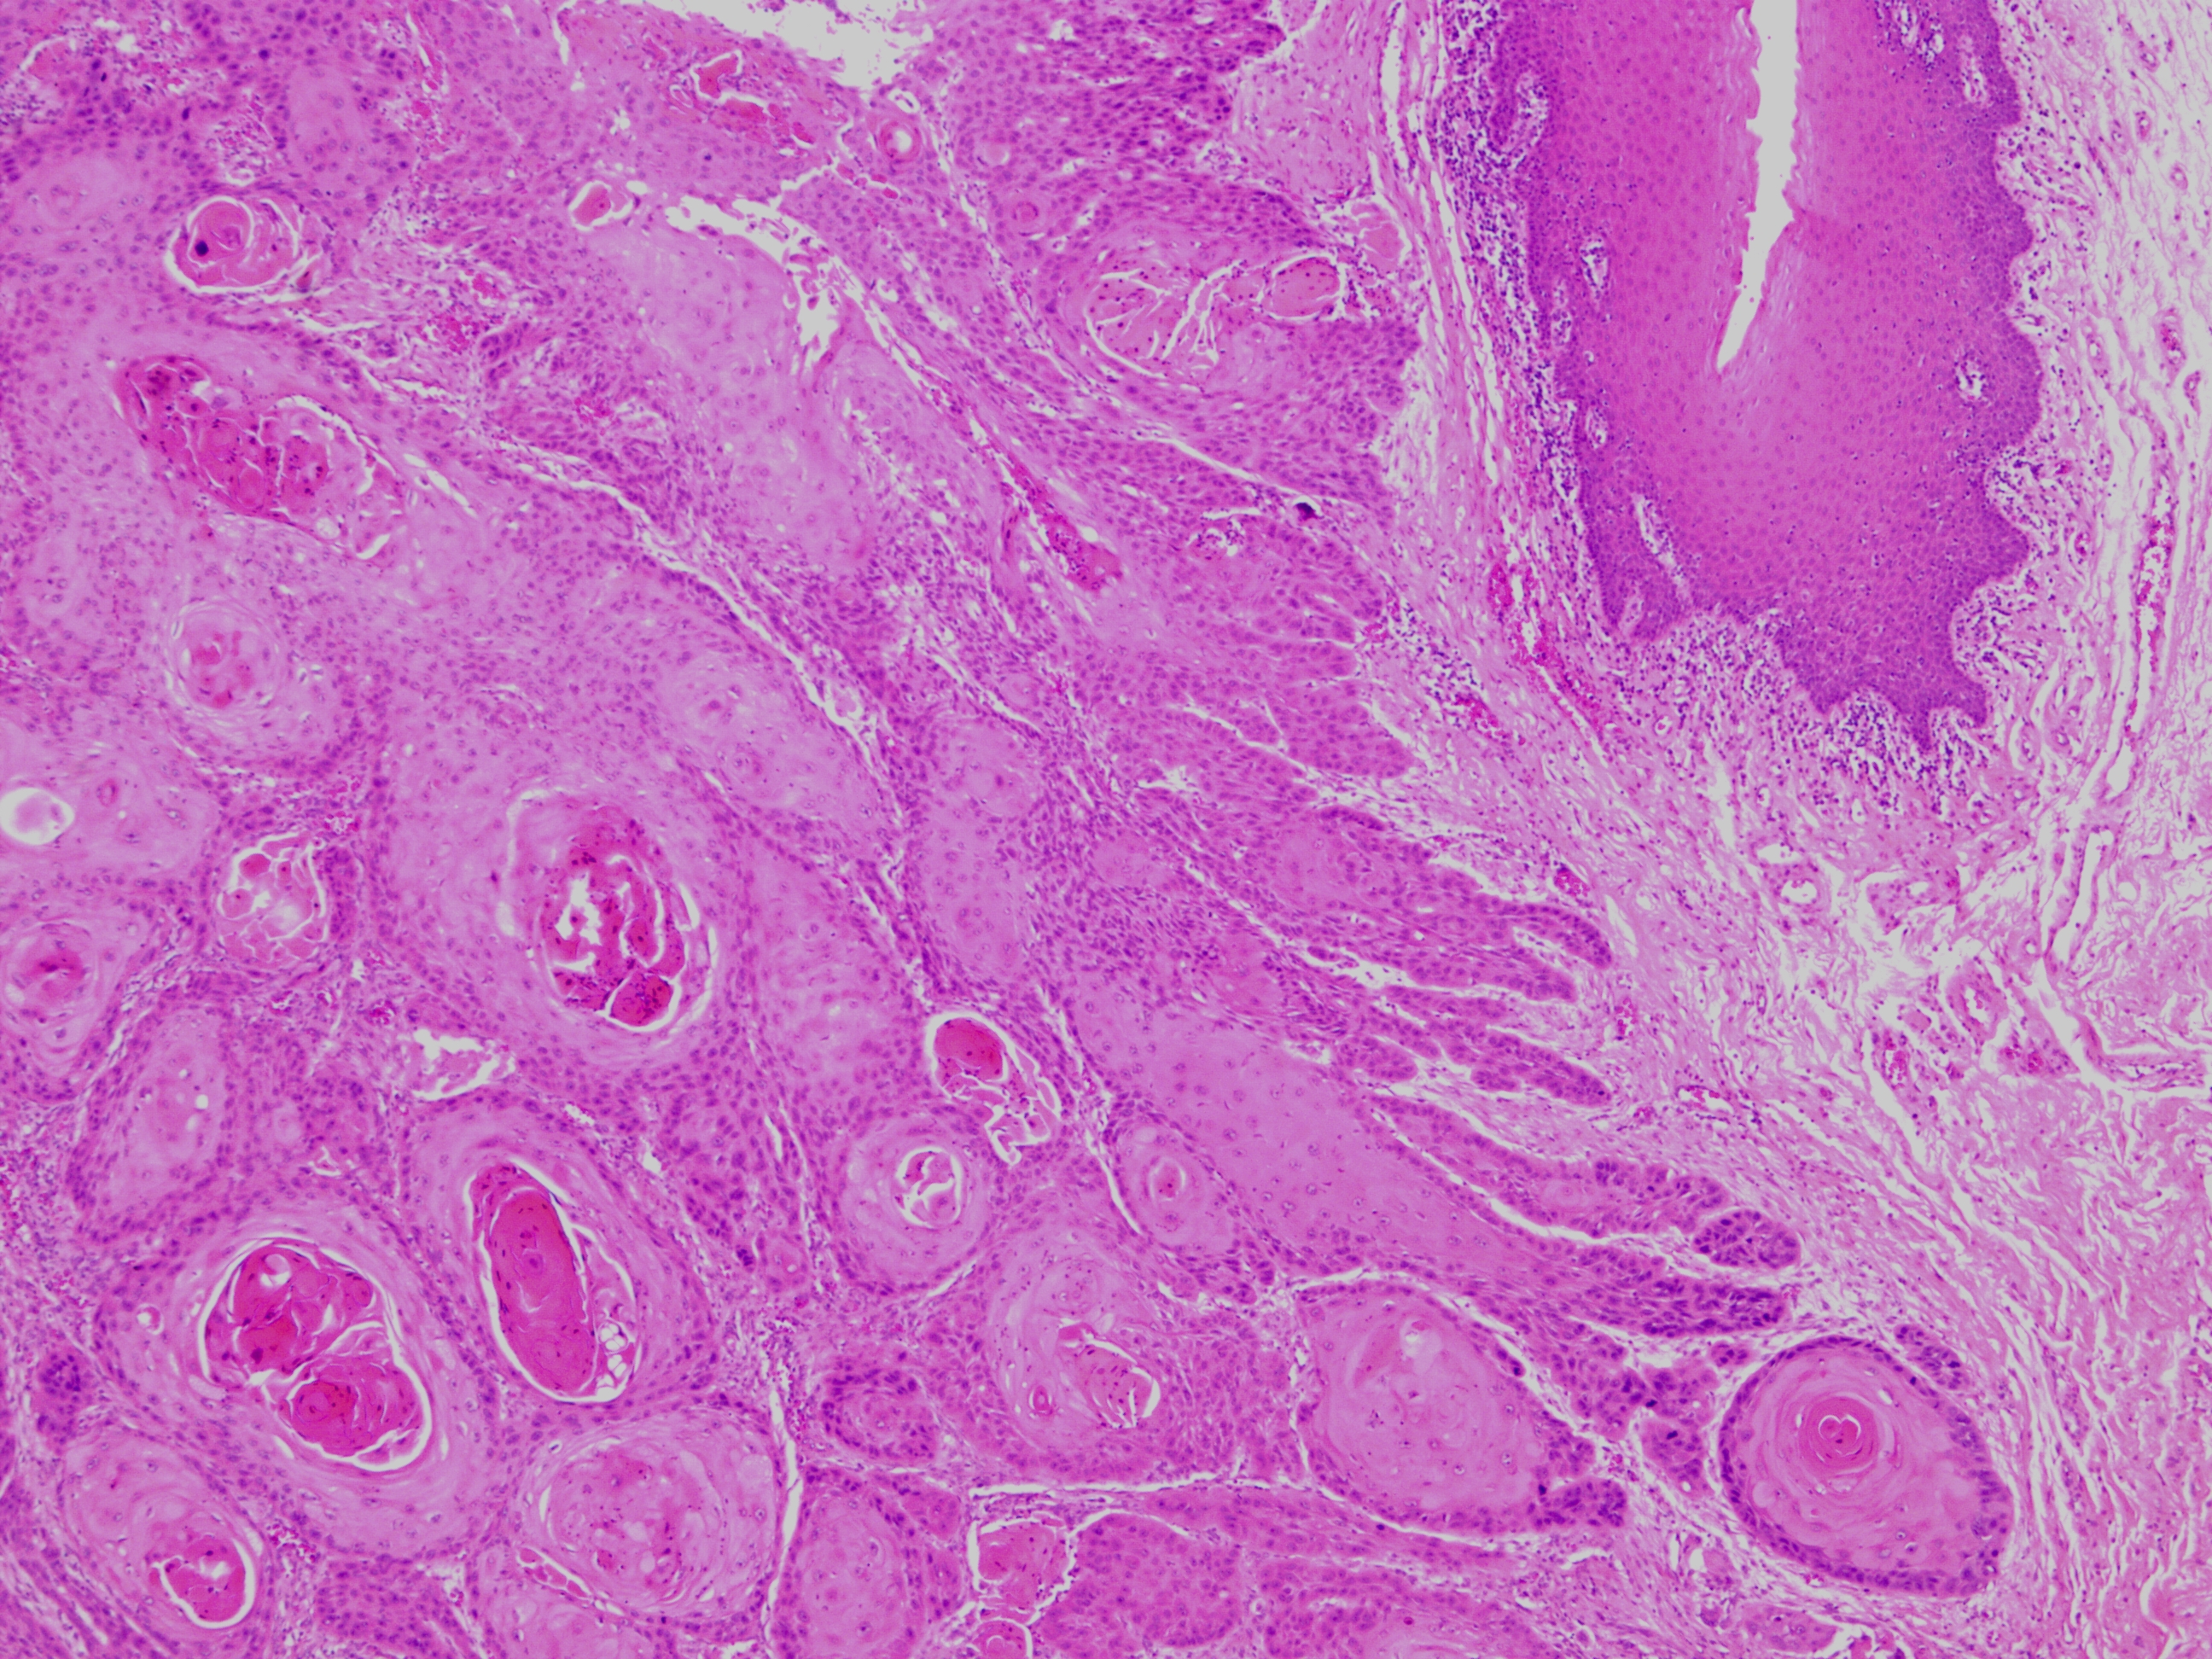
(H&E, original magnification x40)
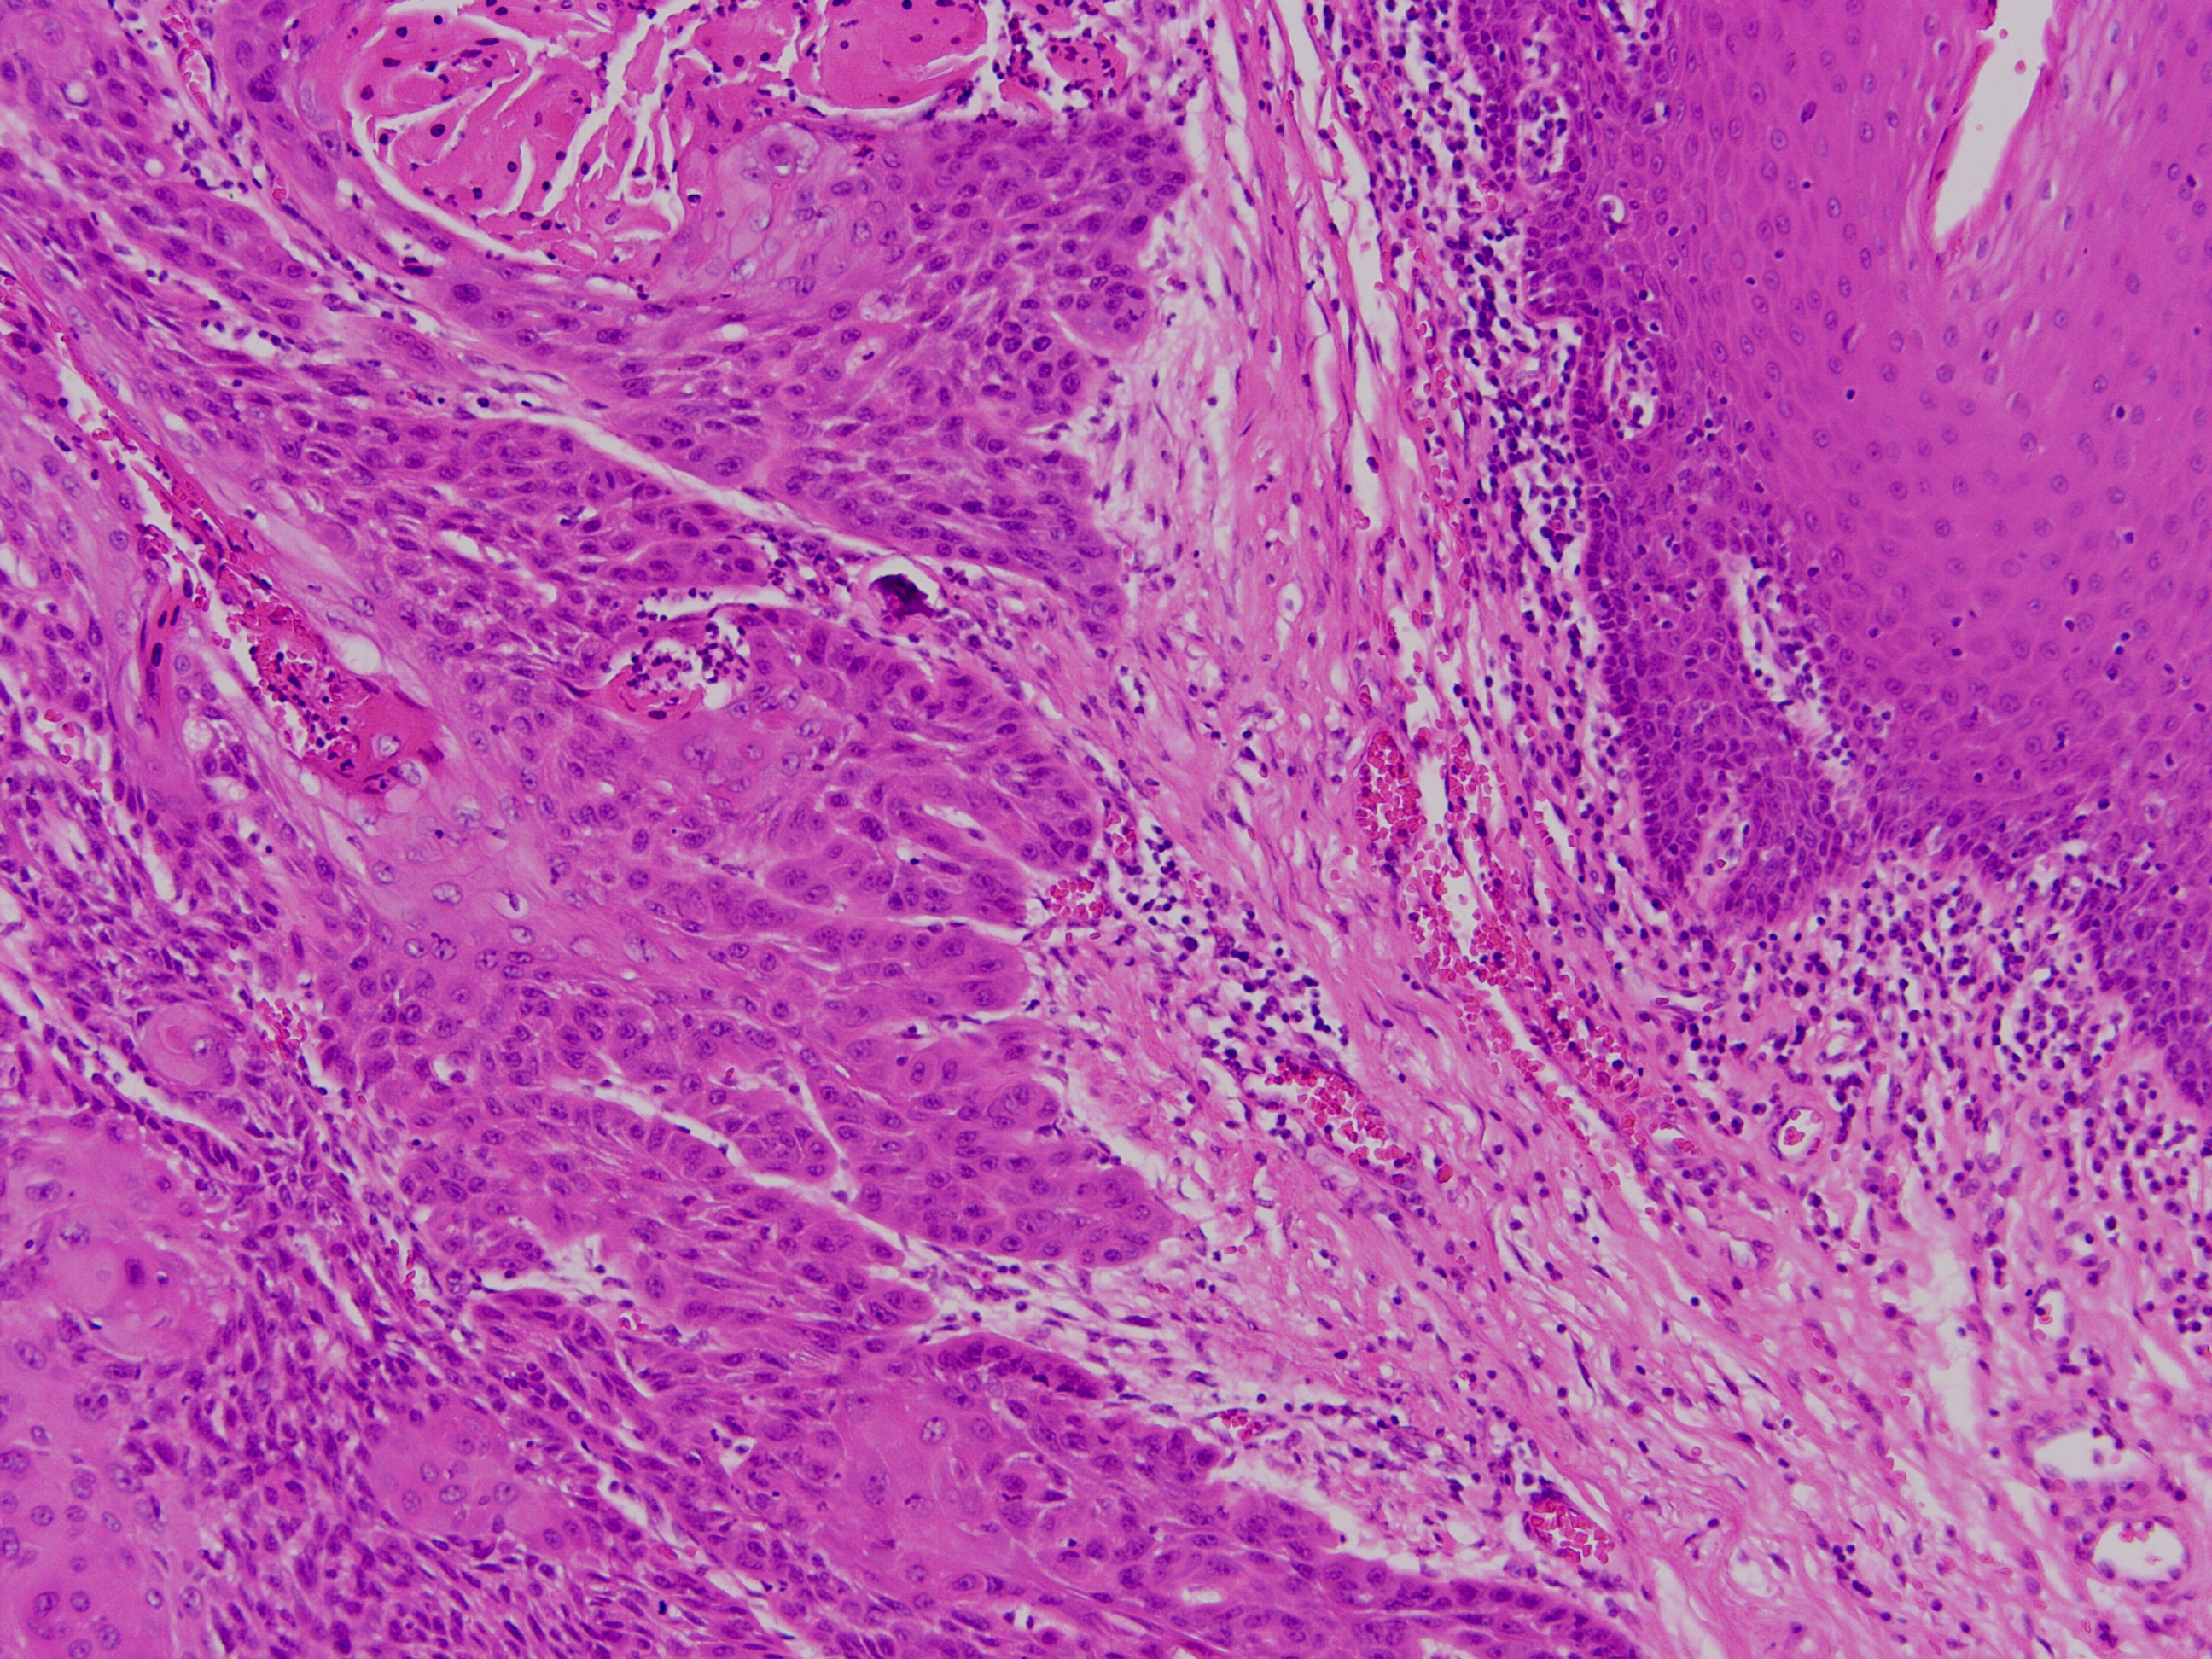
(H&E, original magnification x100)
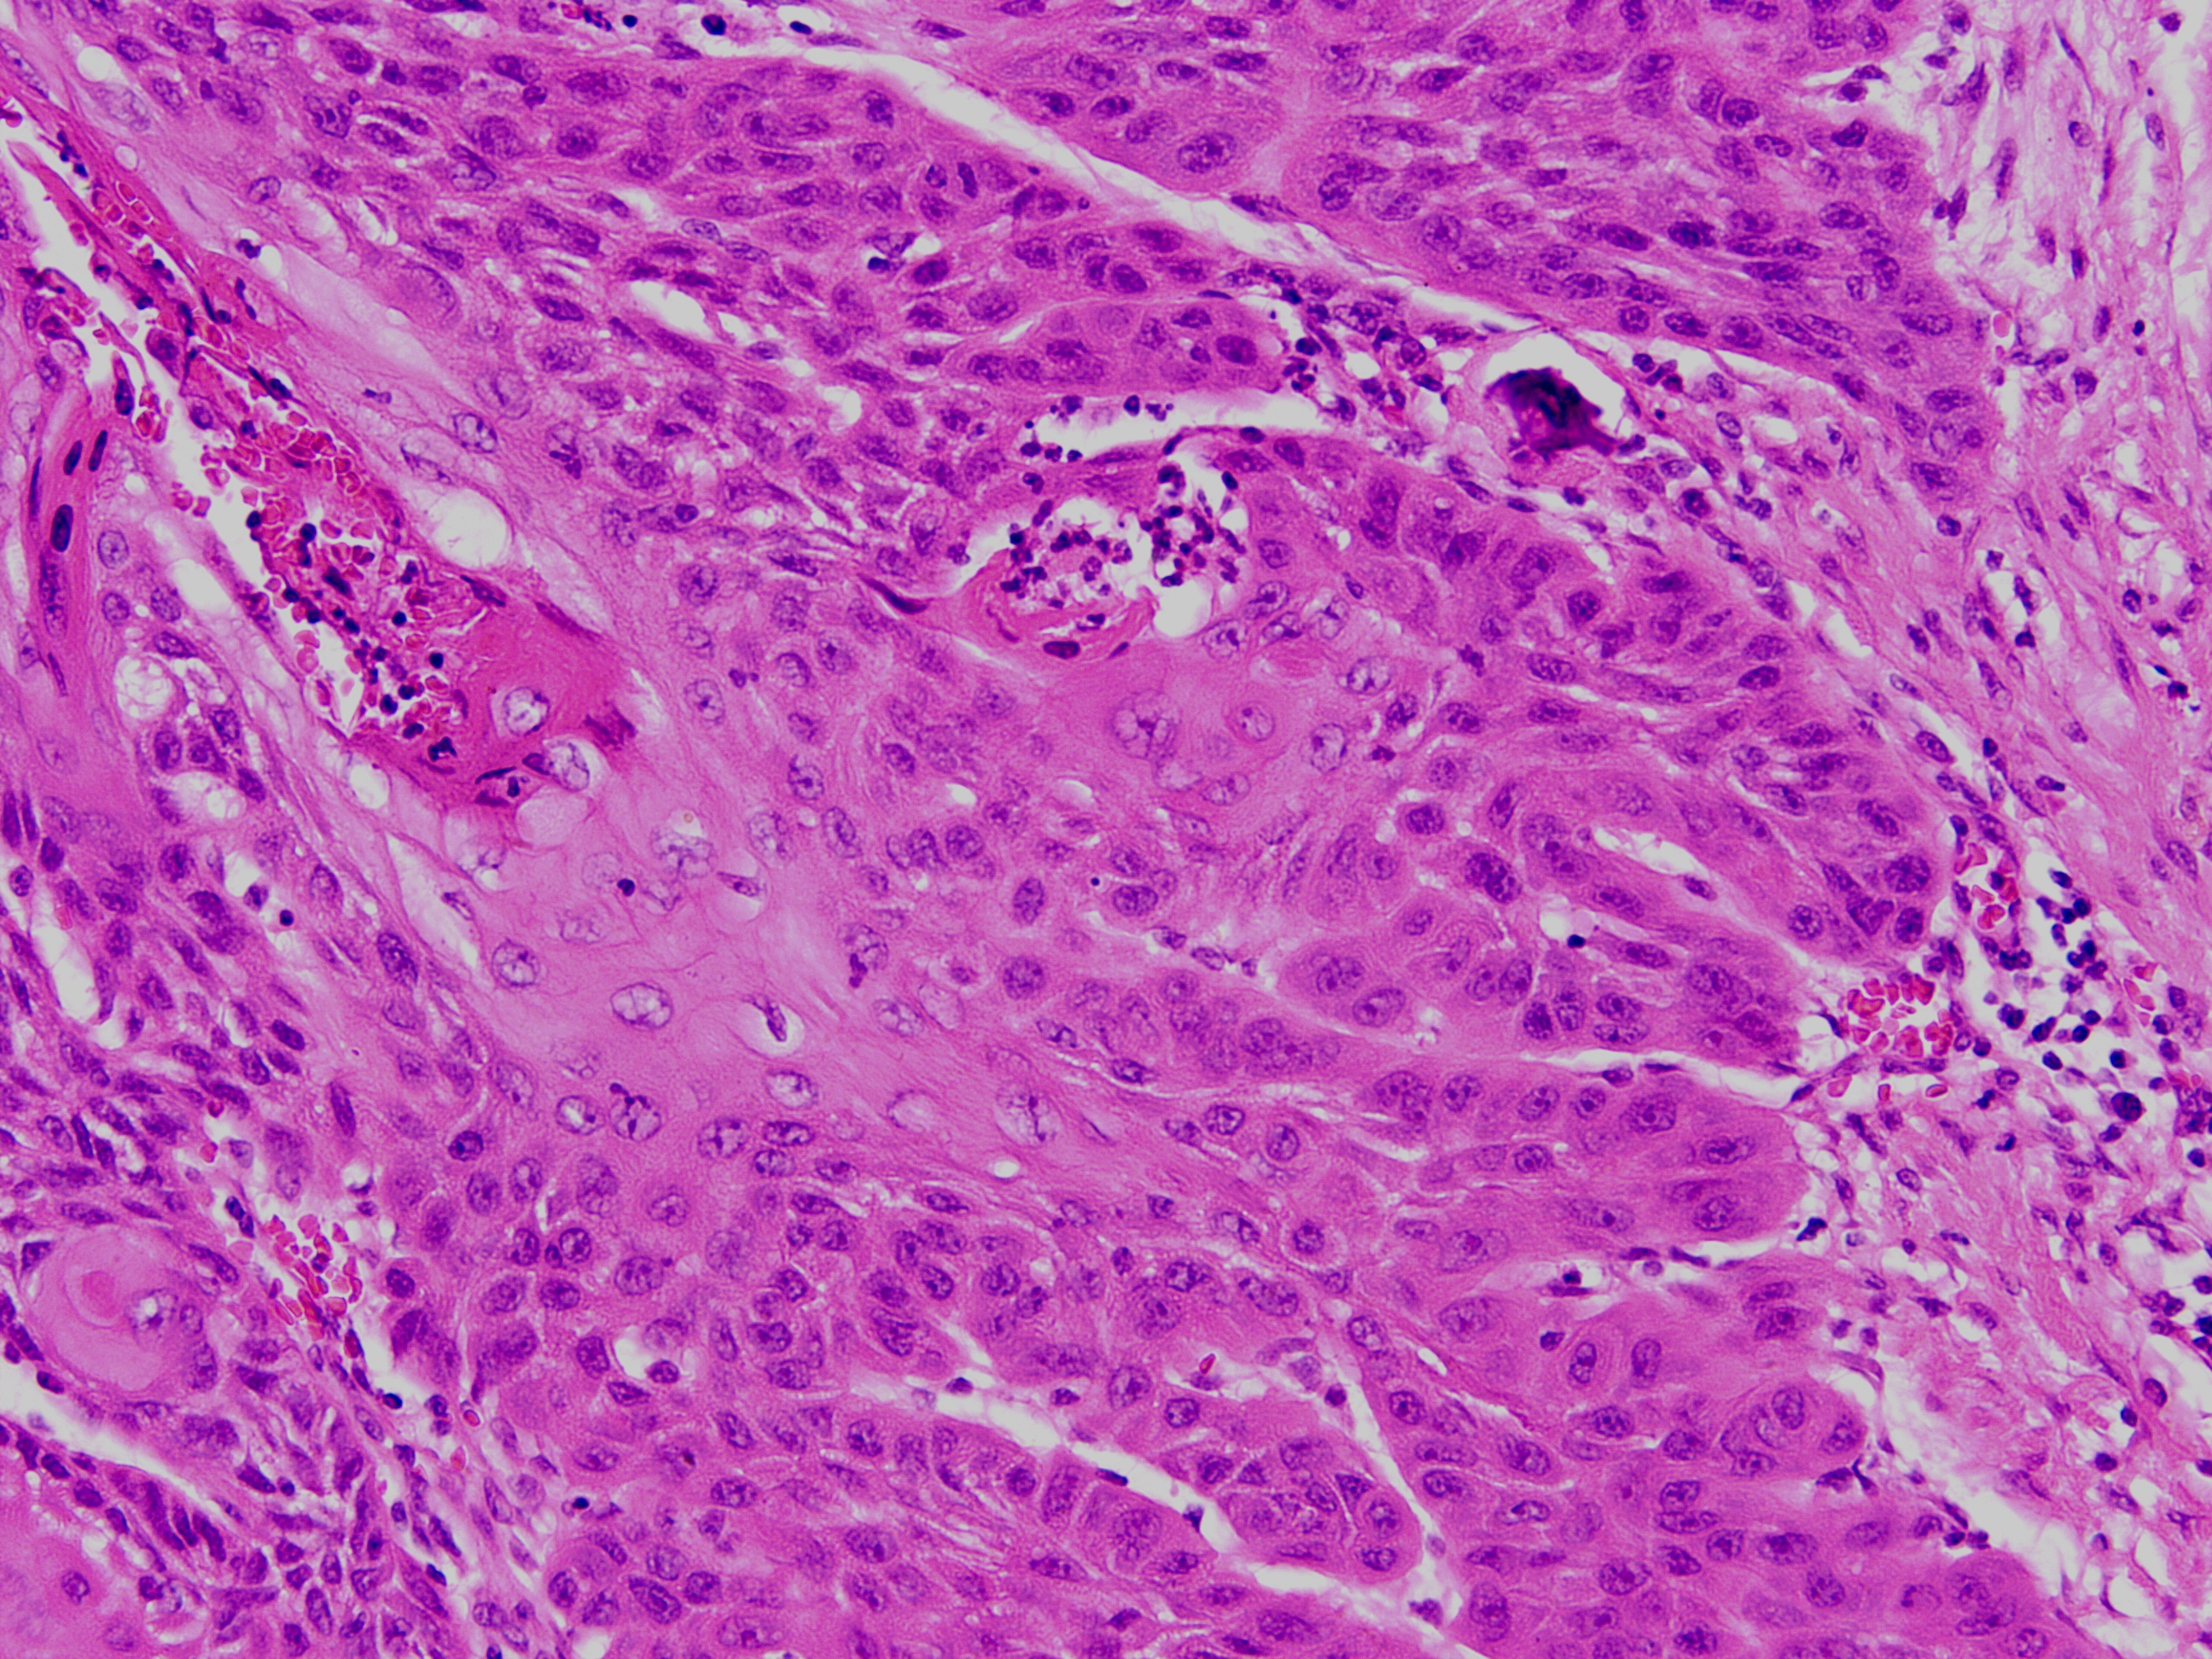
(H&E, original magnification x200)
H&E section from the tongue showing the lesion.
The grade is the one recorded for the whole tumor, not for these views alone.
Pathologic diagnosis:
Oral squamous cell carcinoma, well differentiated.